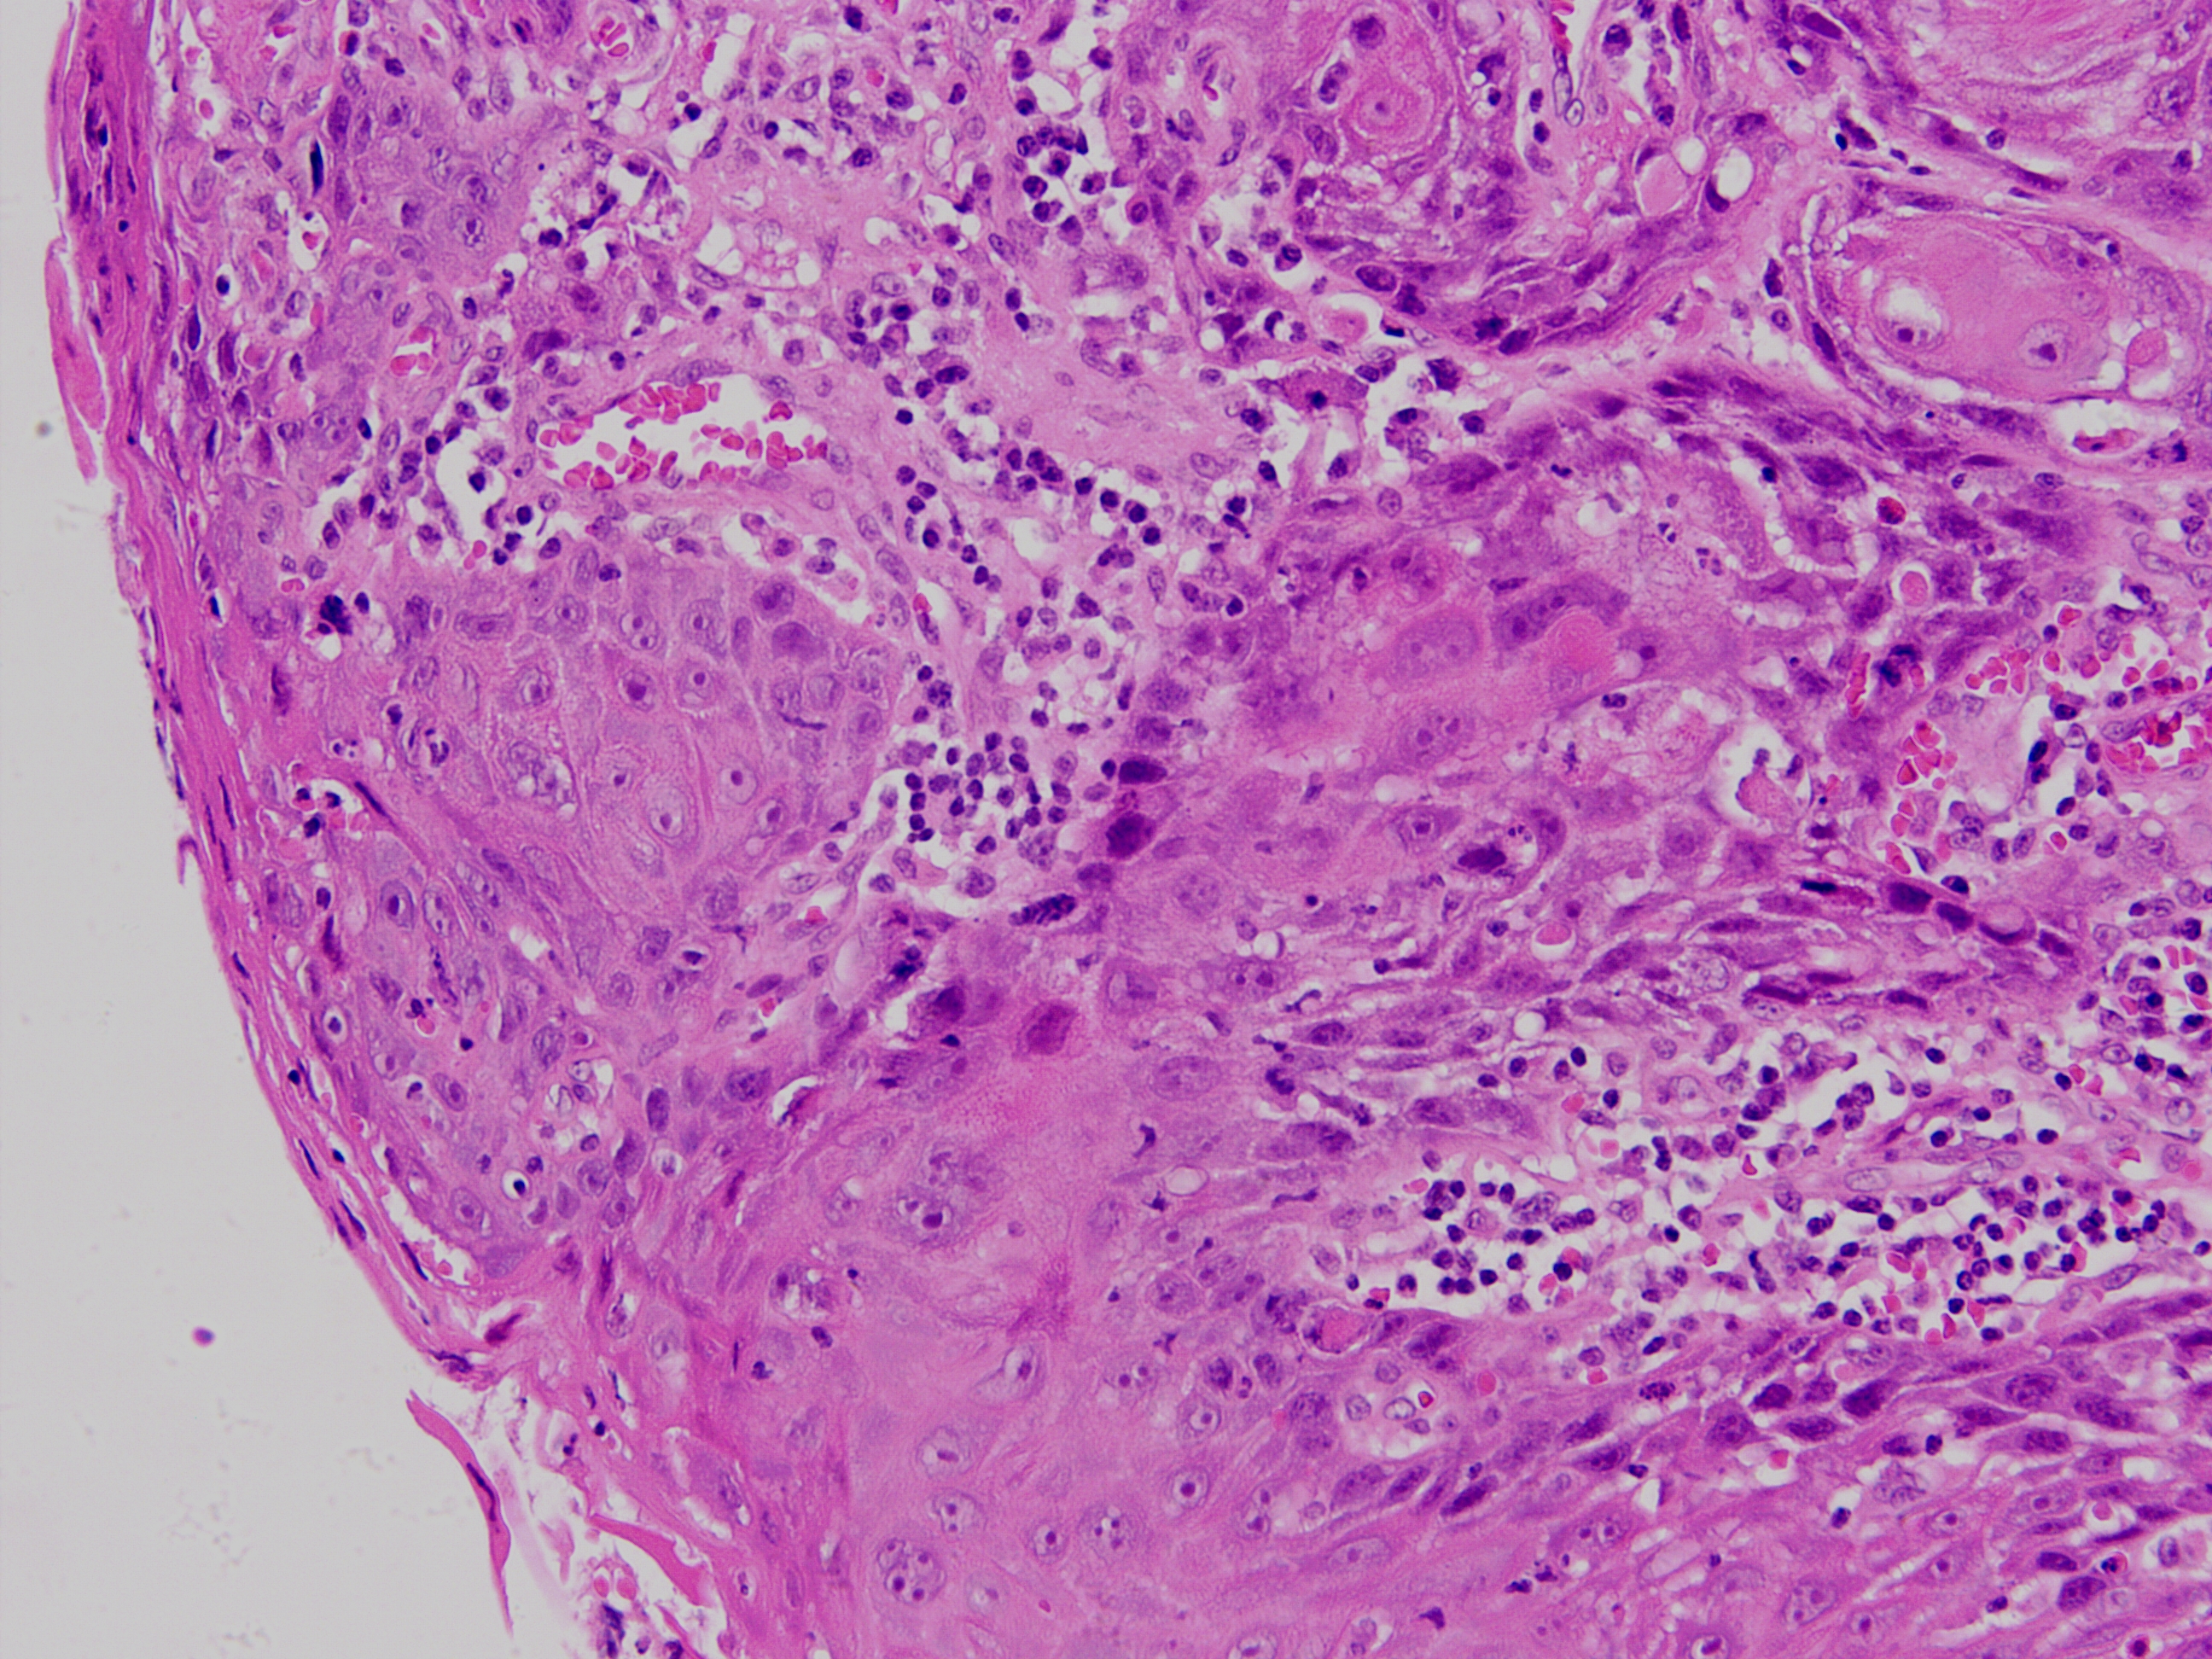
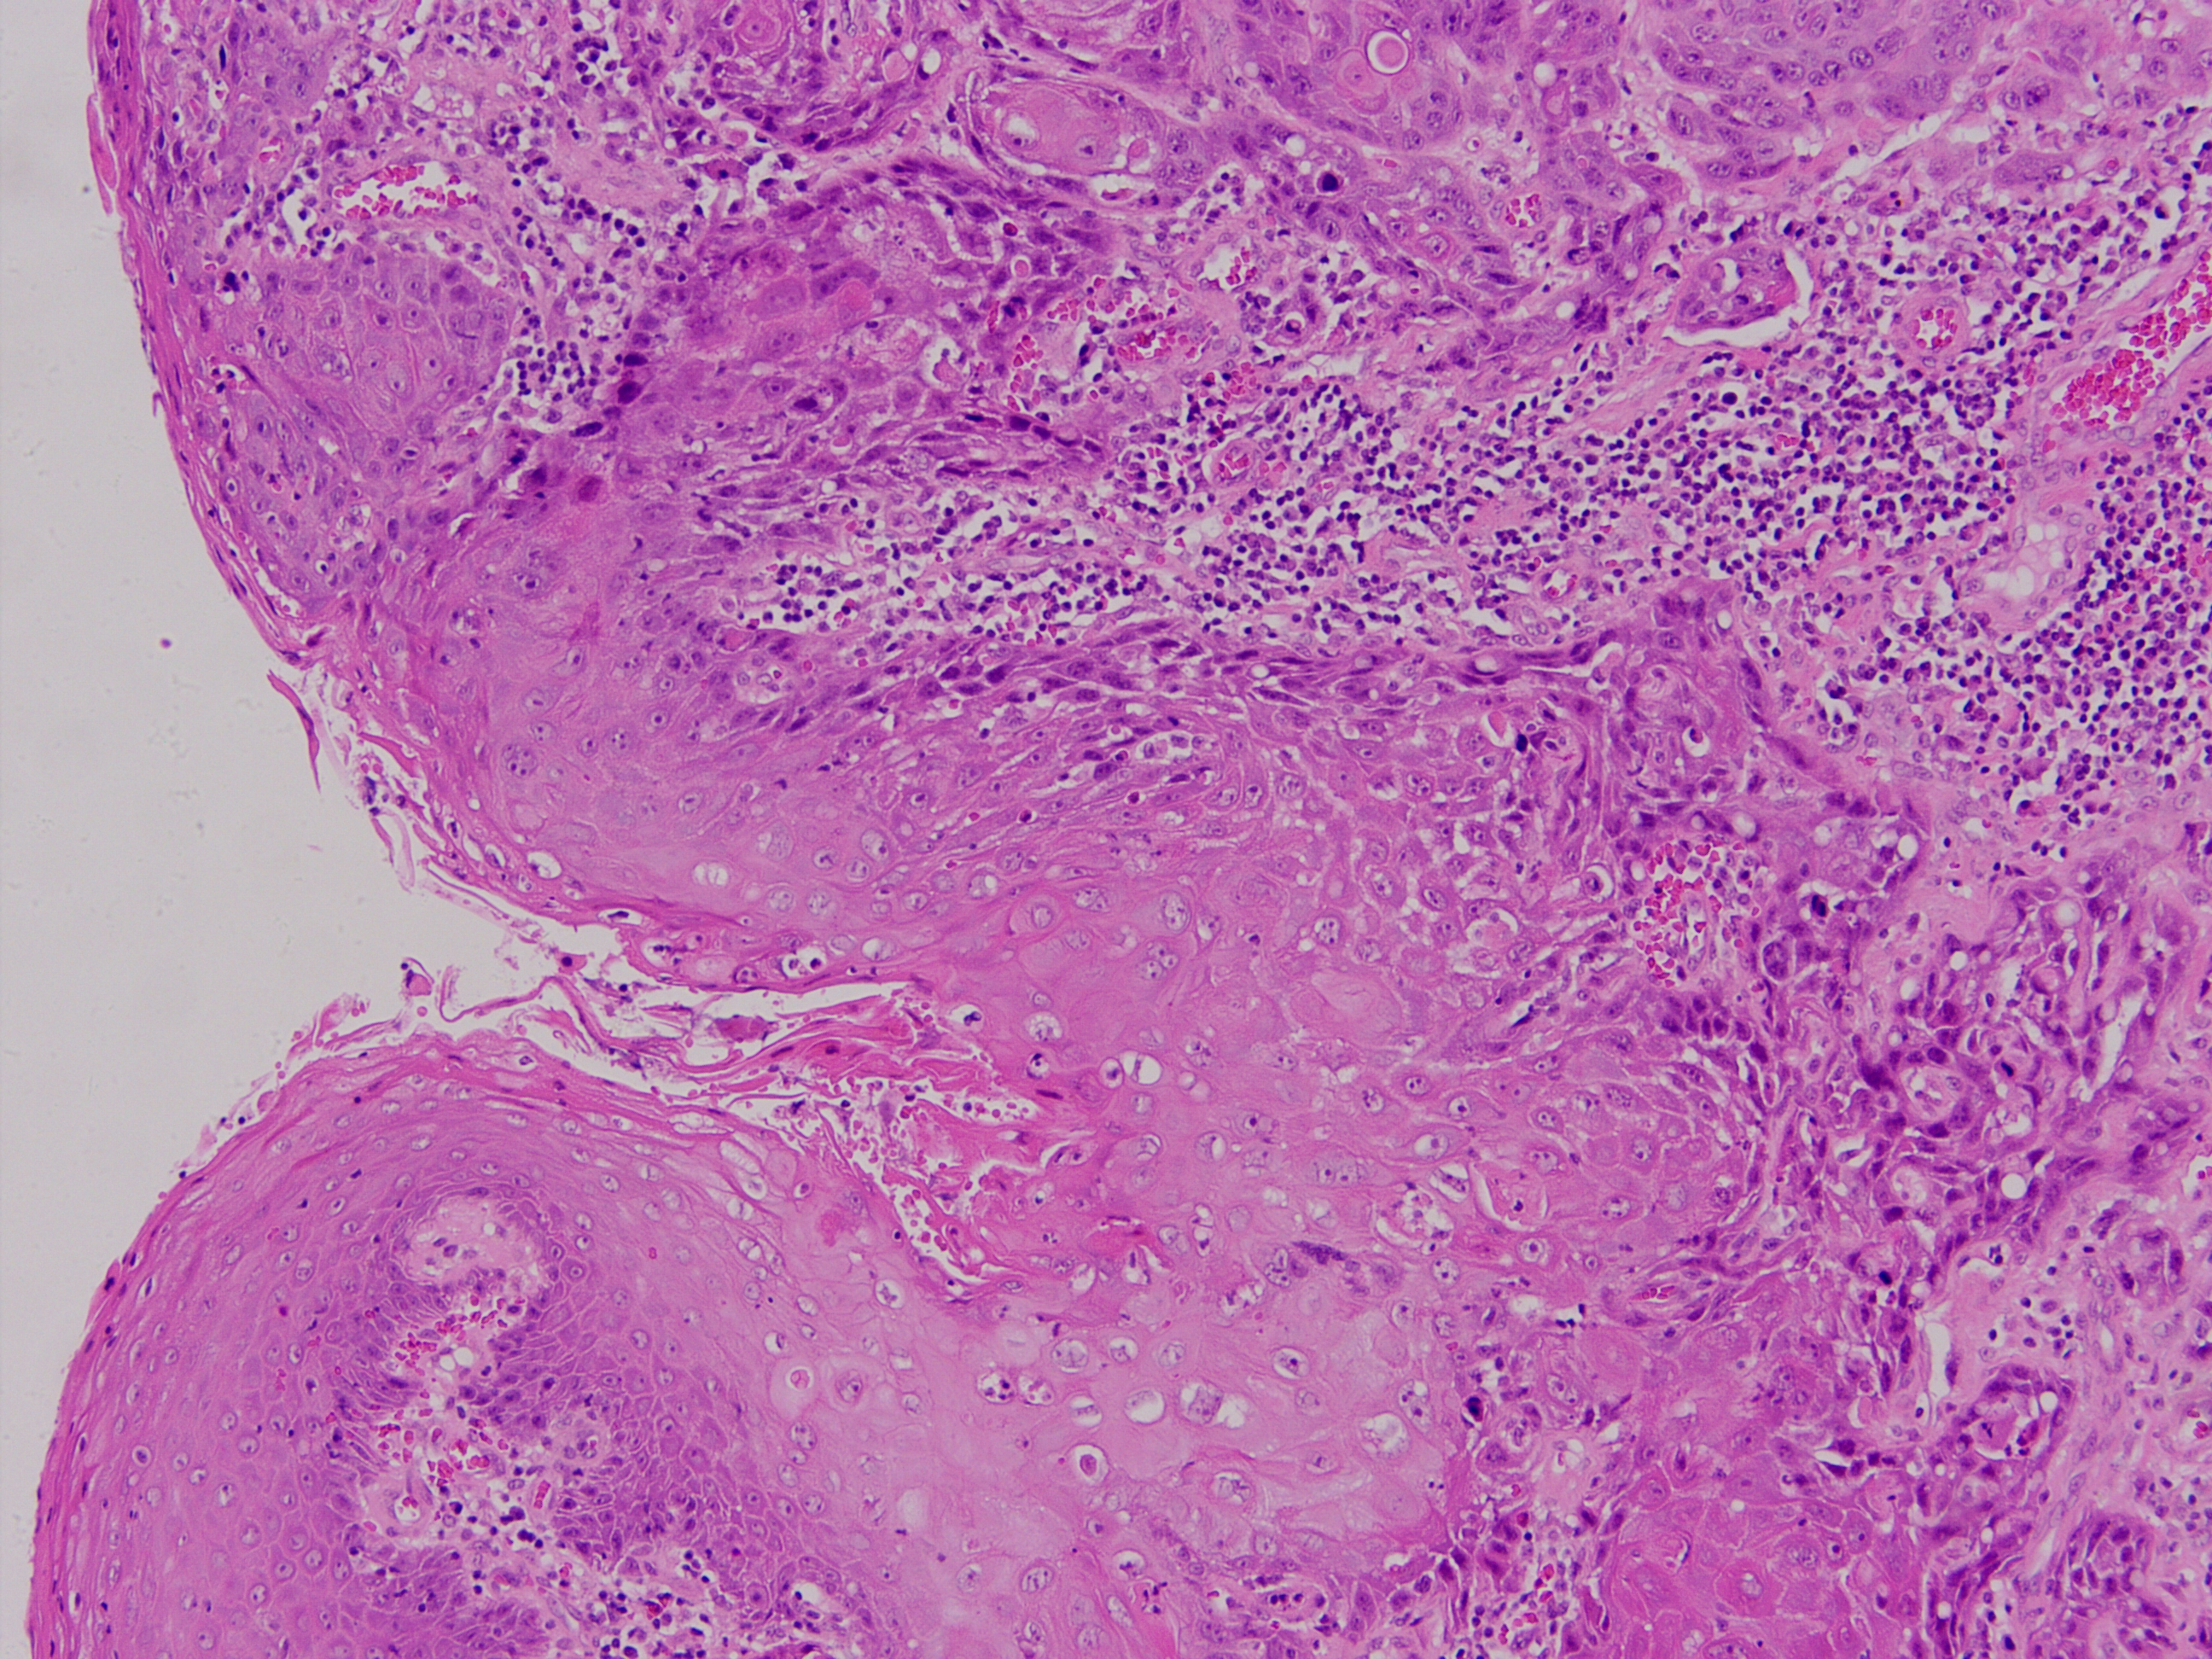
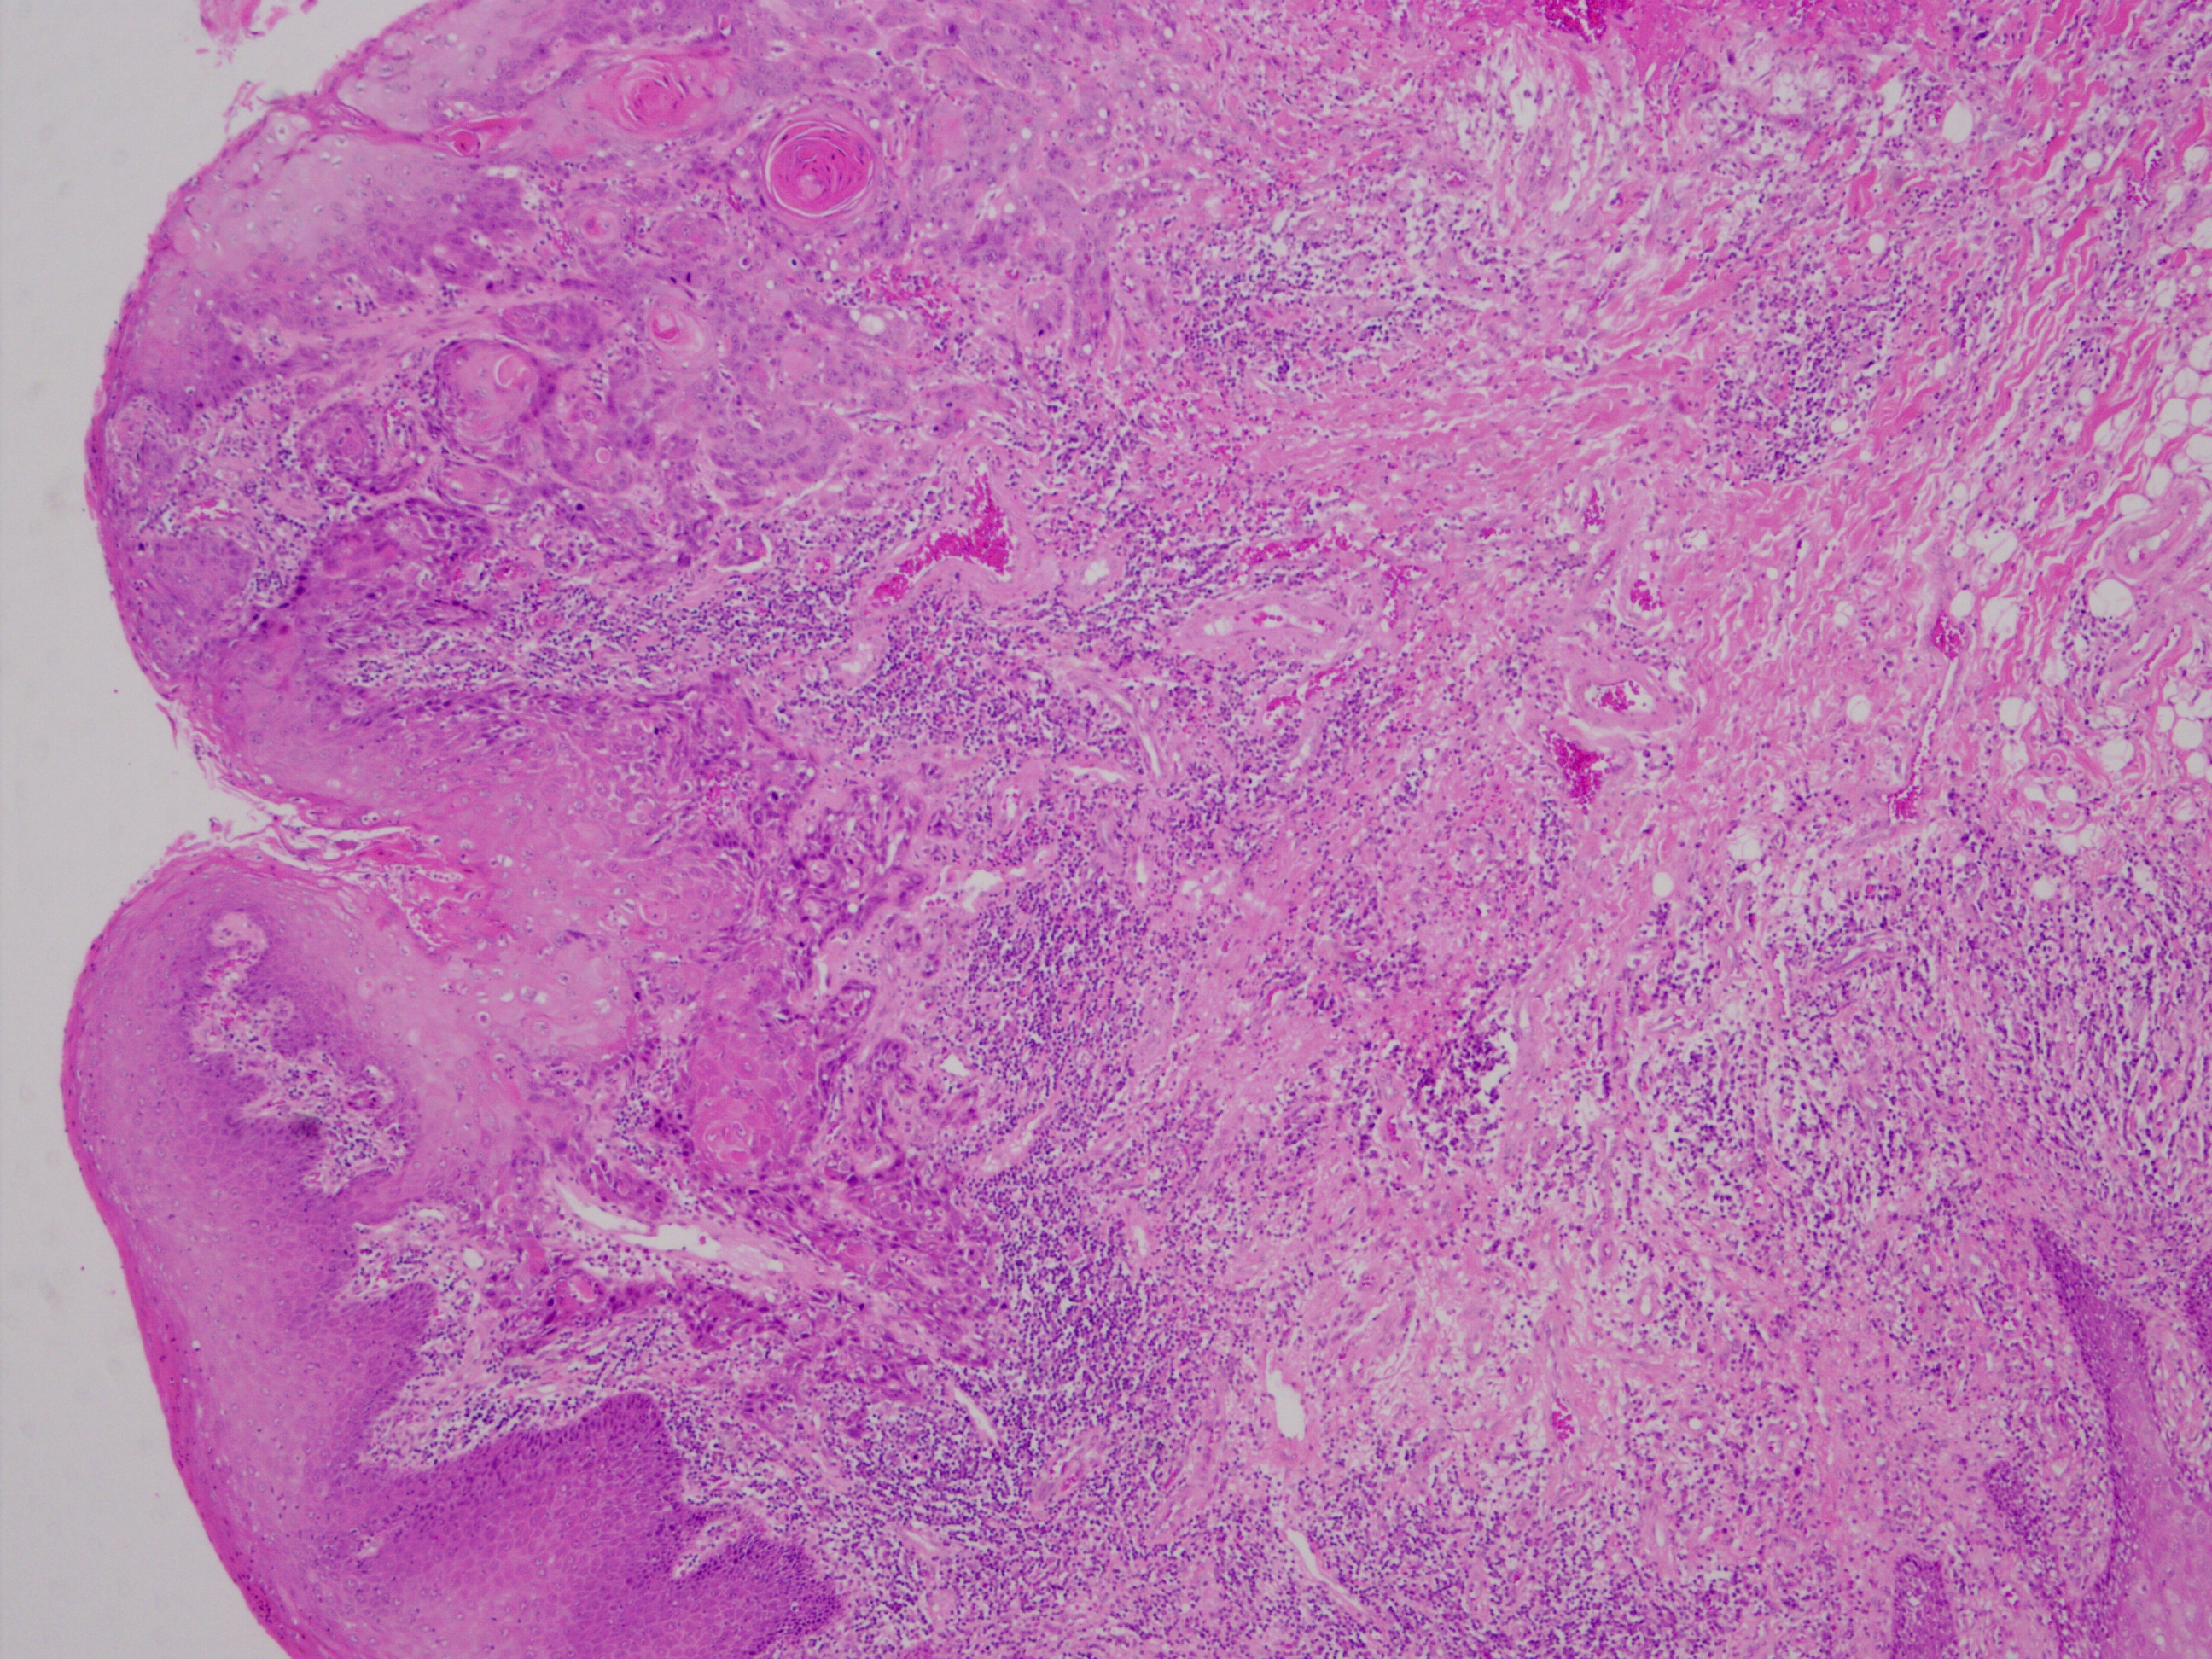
H&E section from the inner cheek showing the tumor with objectives of 20×, 10× and 4×, in that order.
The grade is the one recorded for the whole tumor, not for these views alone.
{
  "diagnosis": "oral squamous cell carcinoma",
  "differentiation": "well differentiated"
}